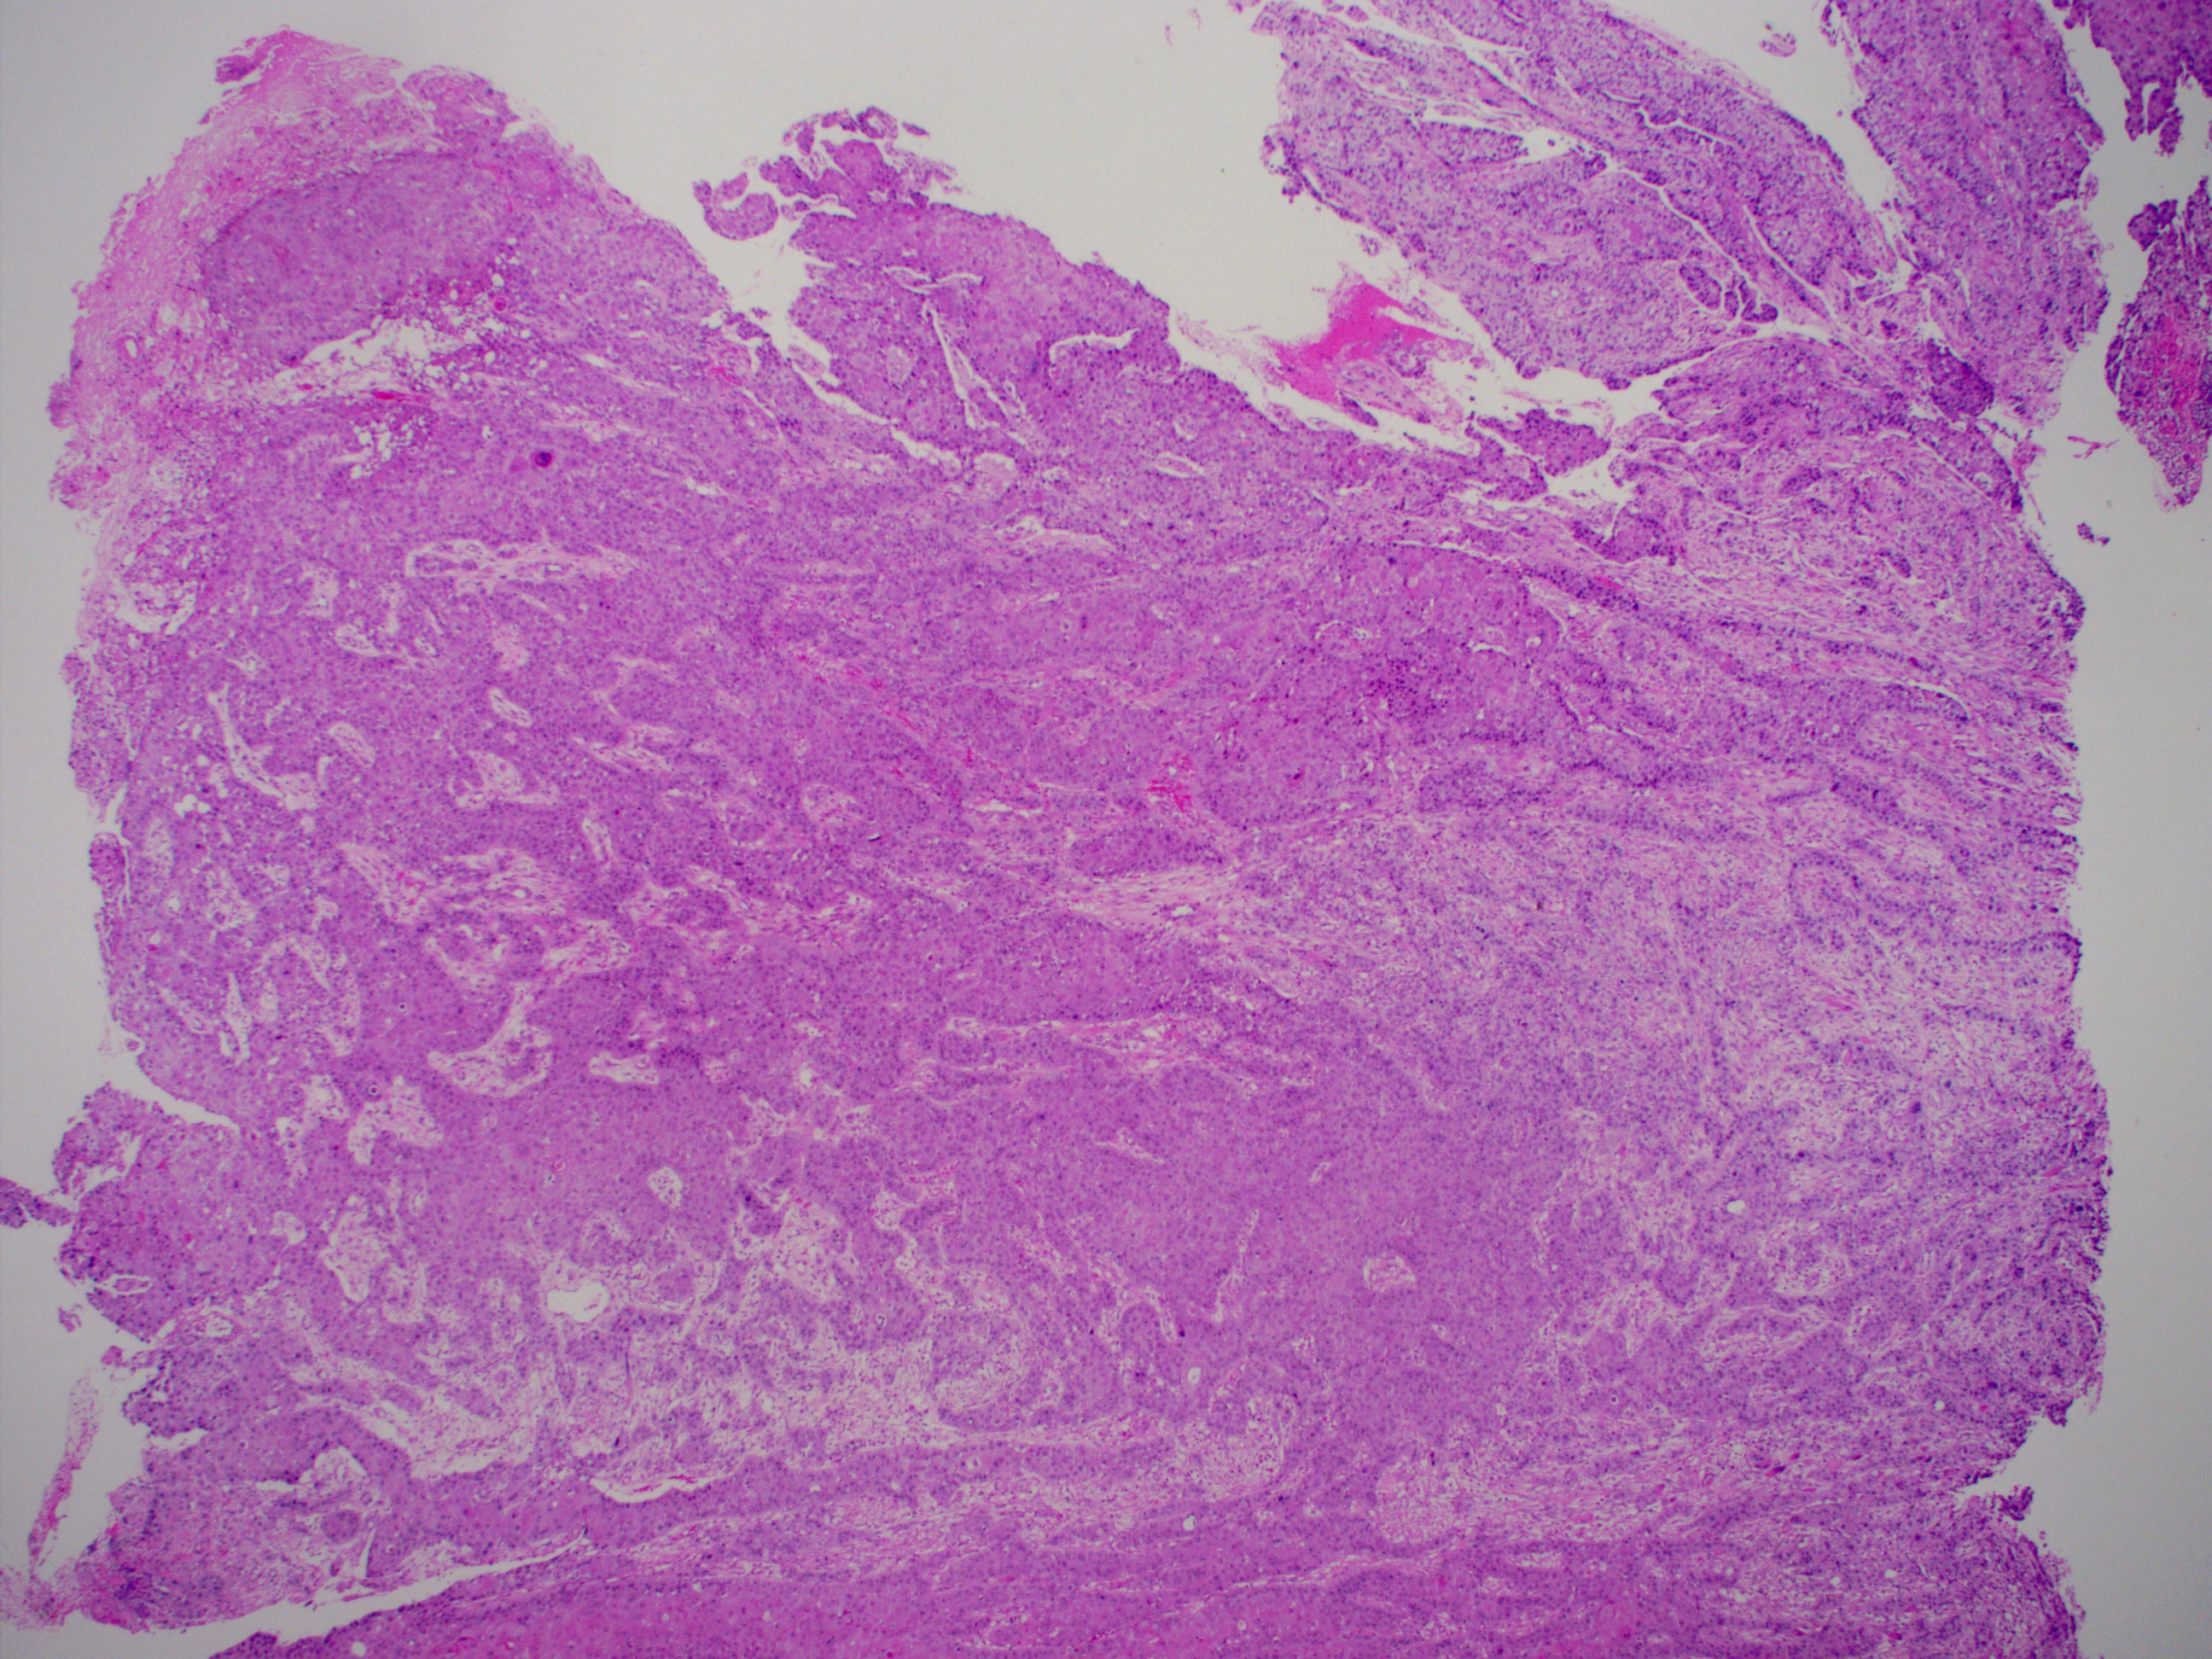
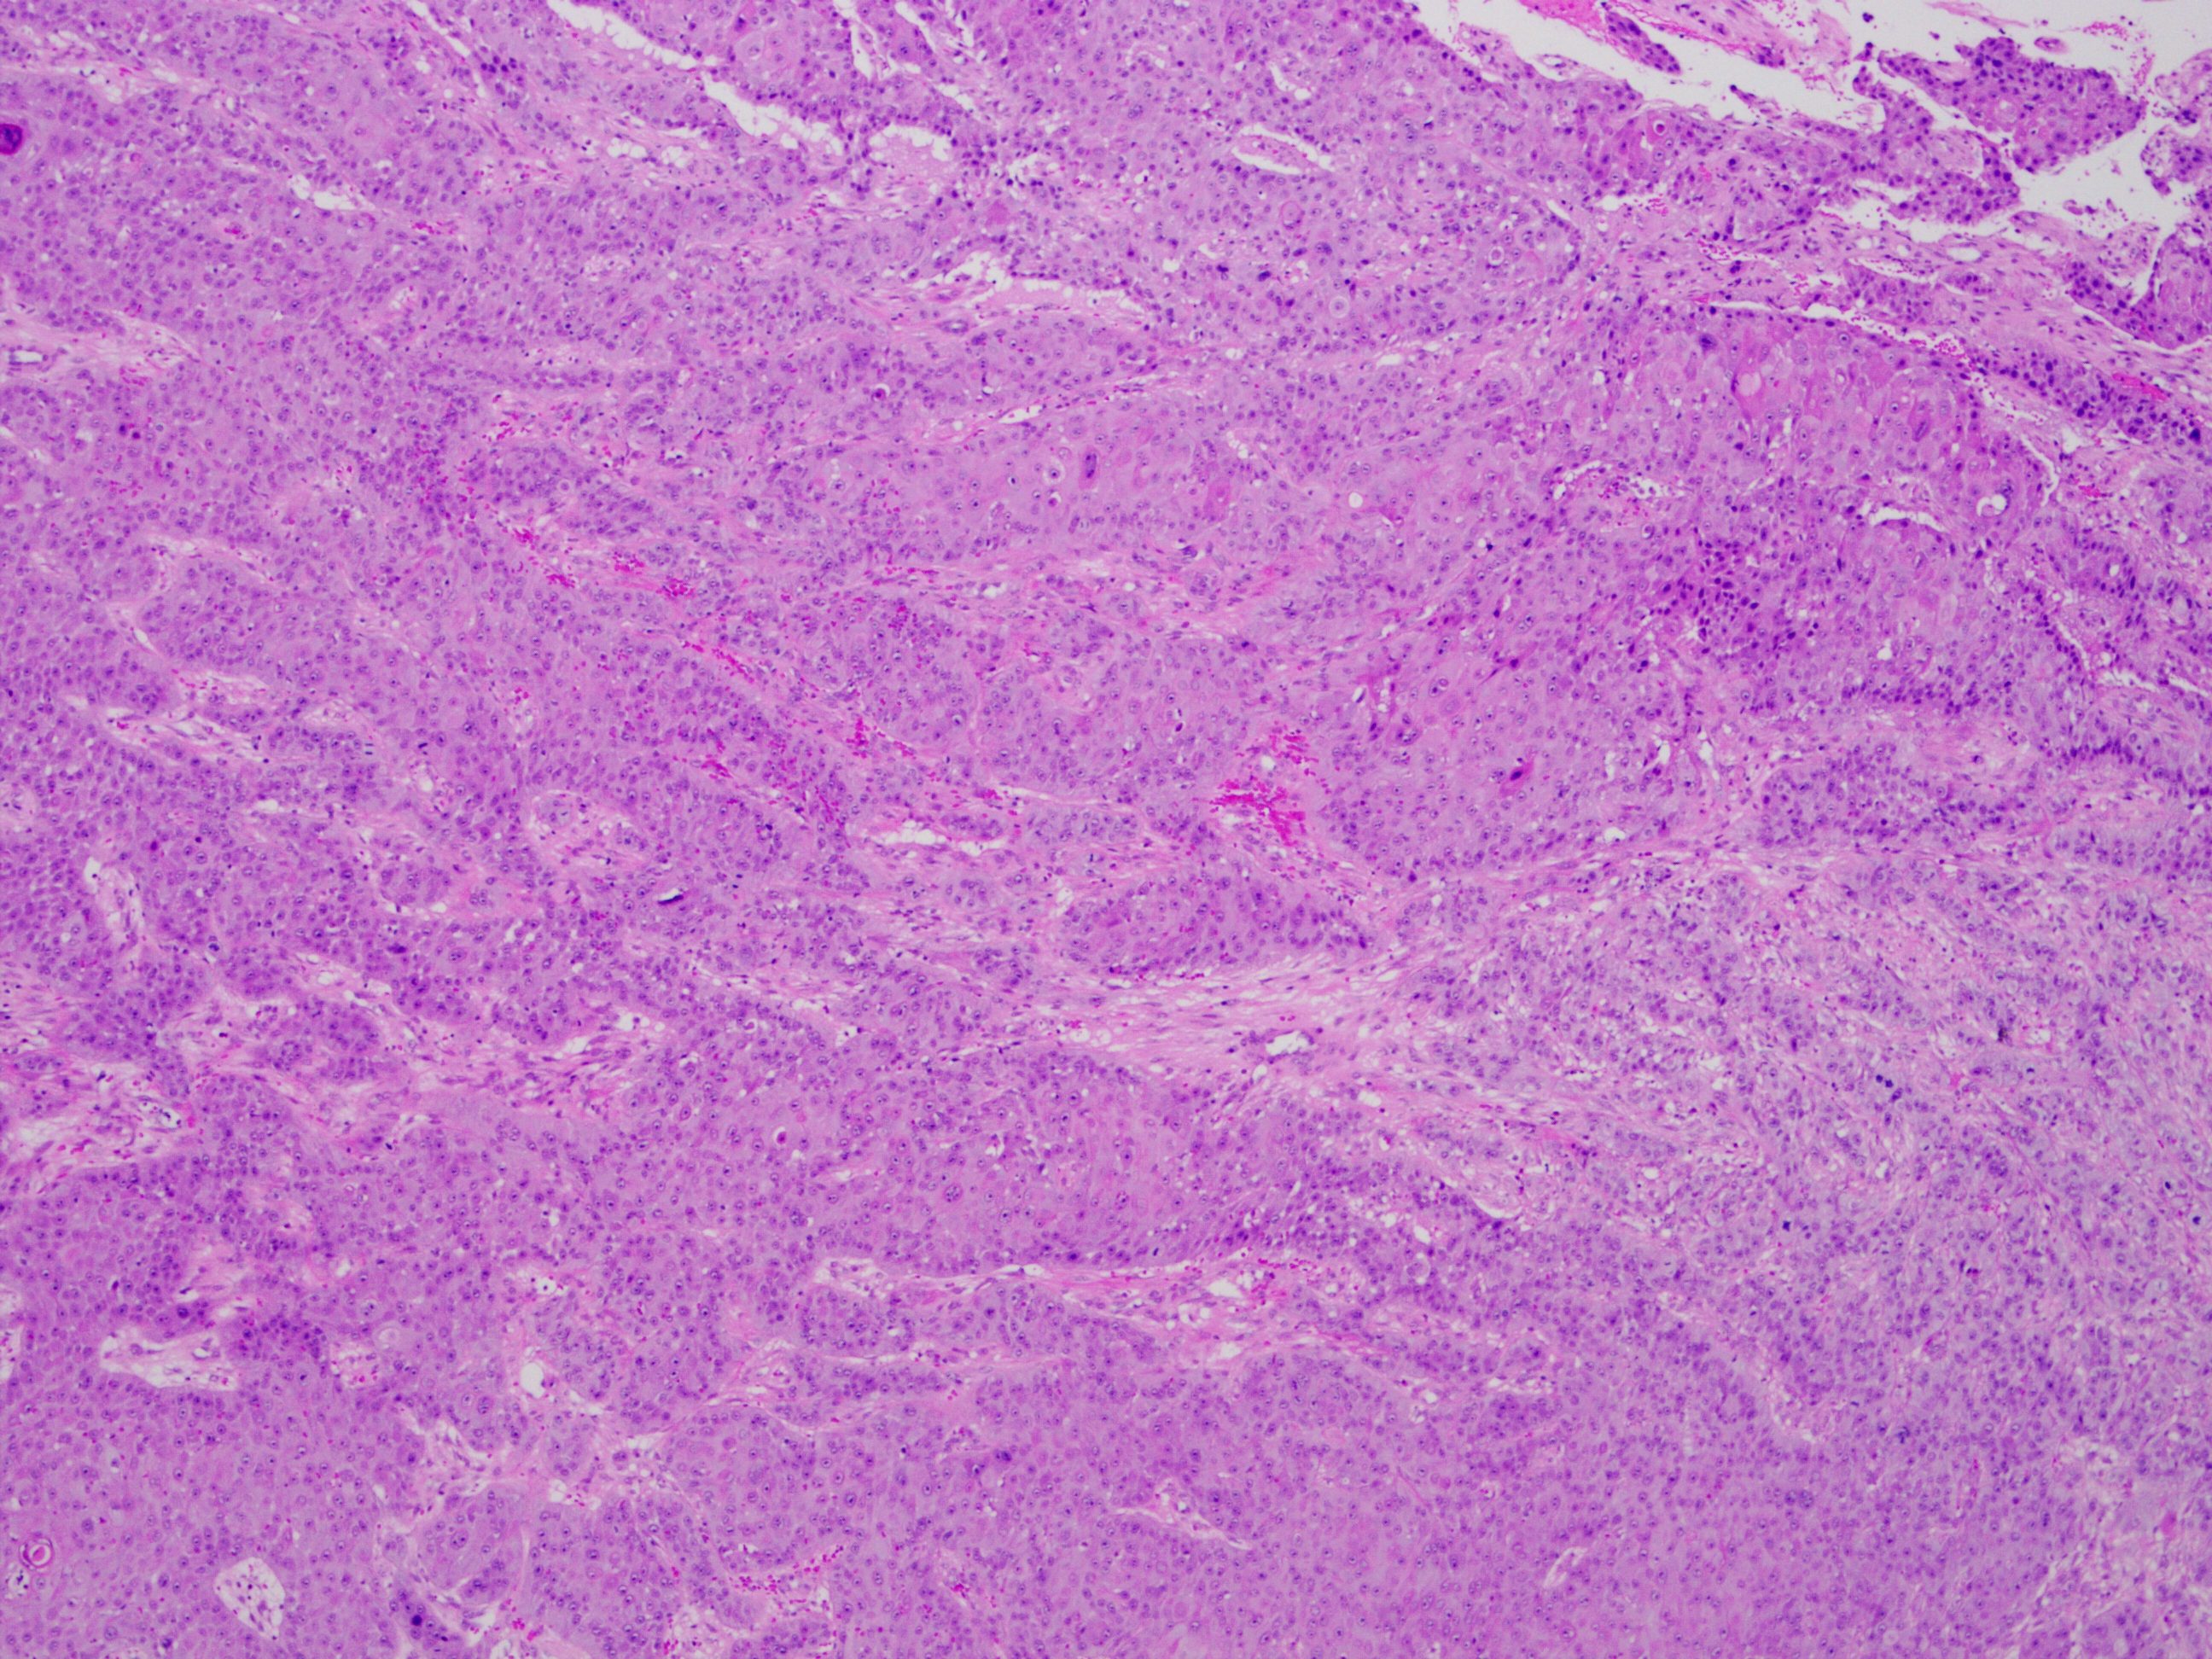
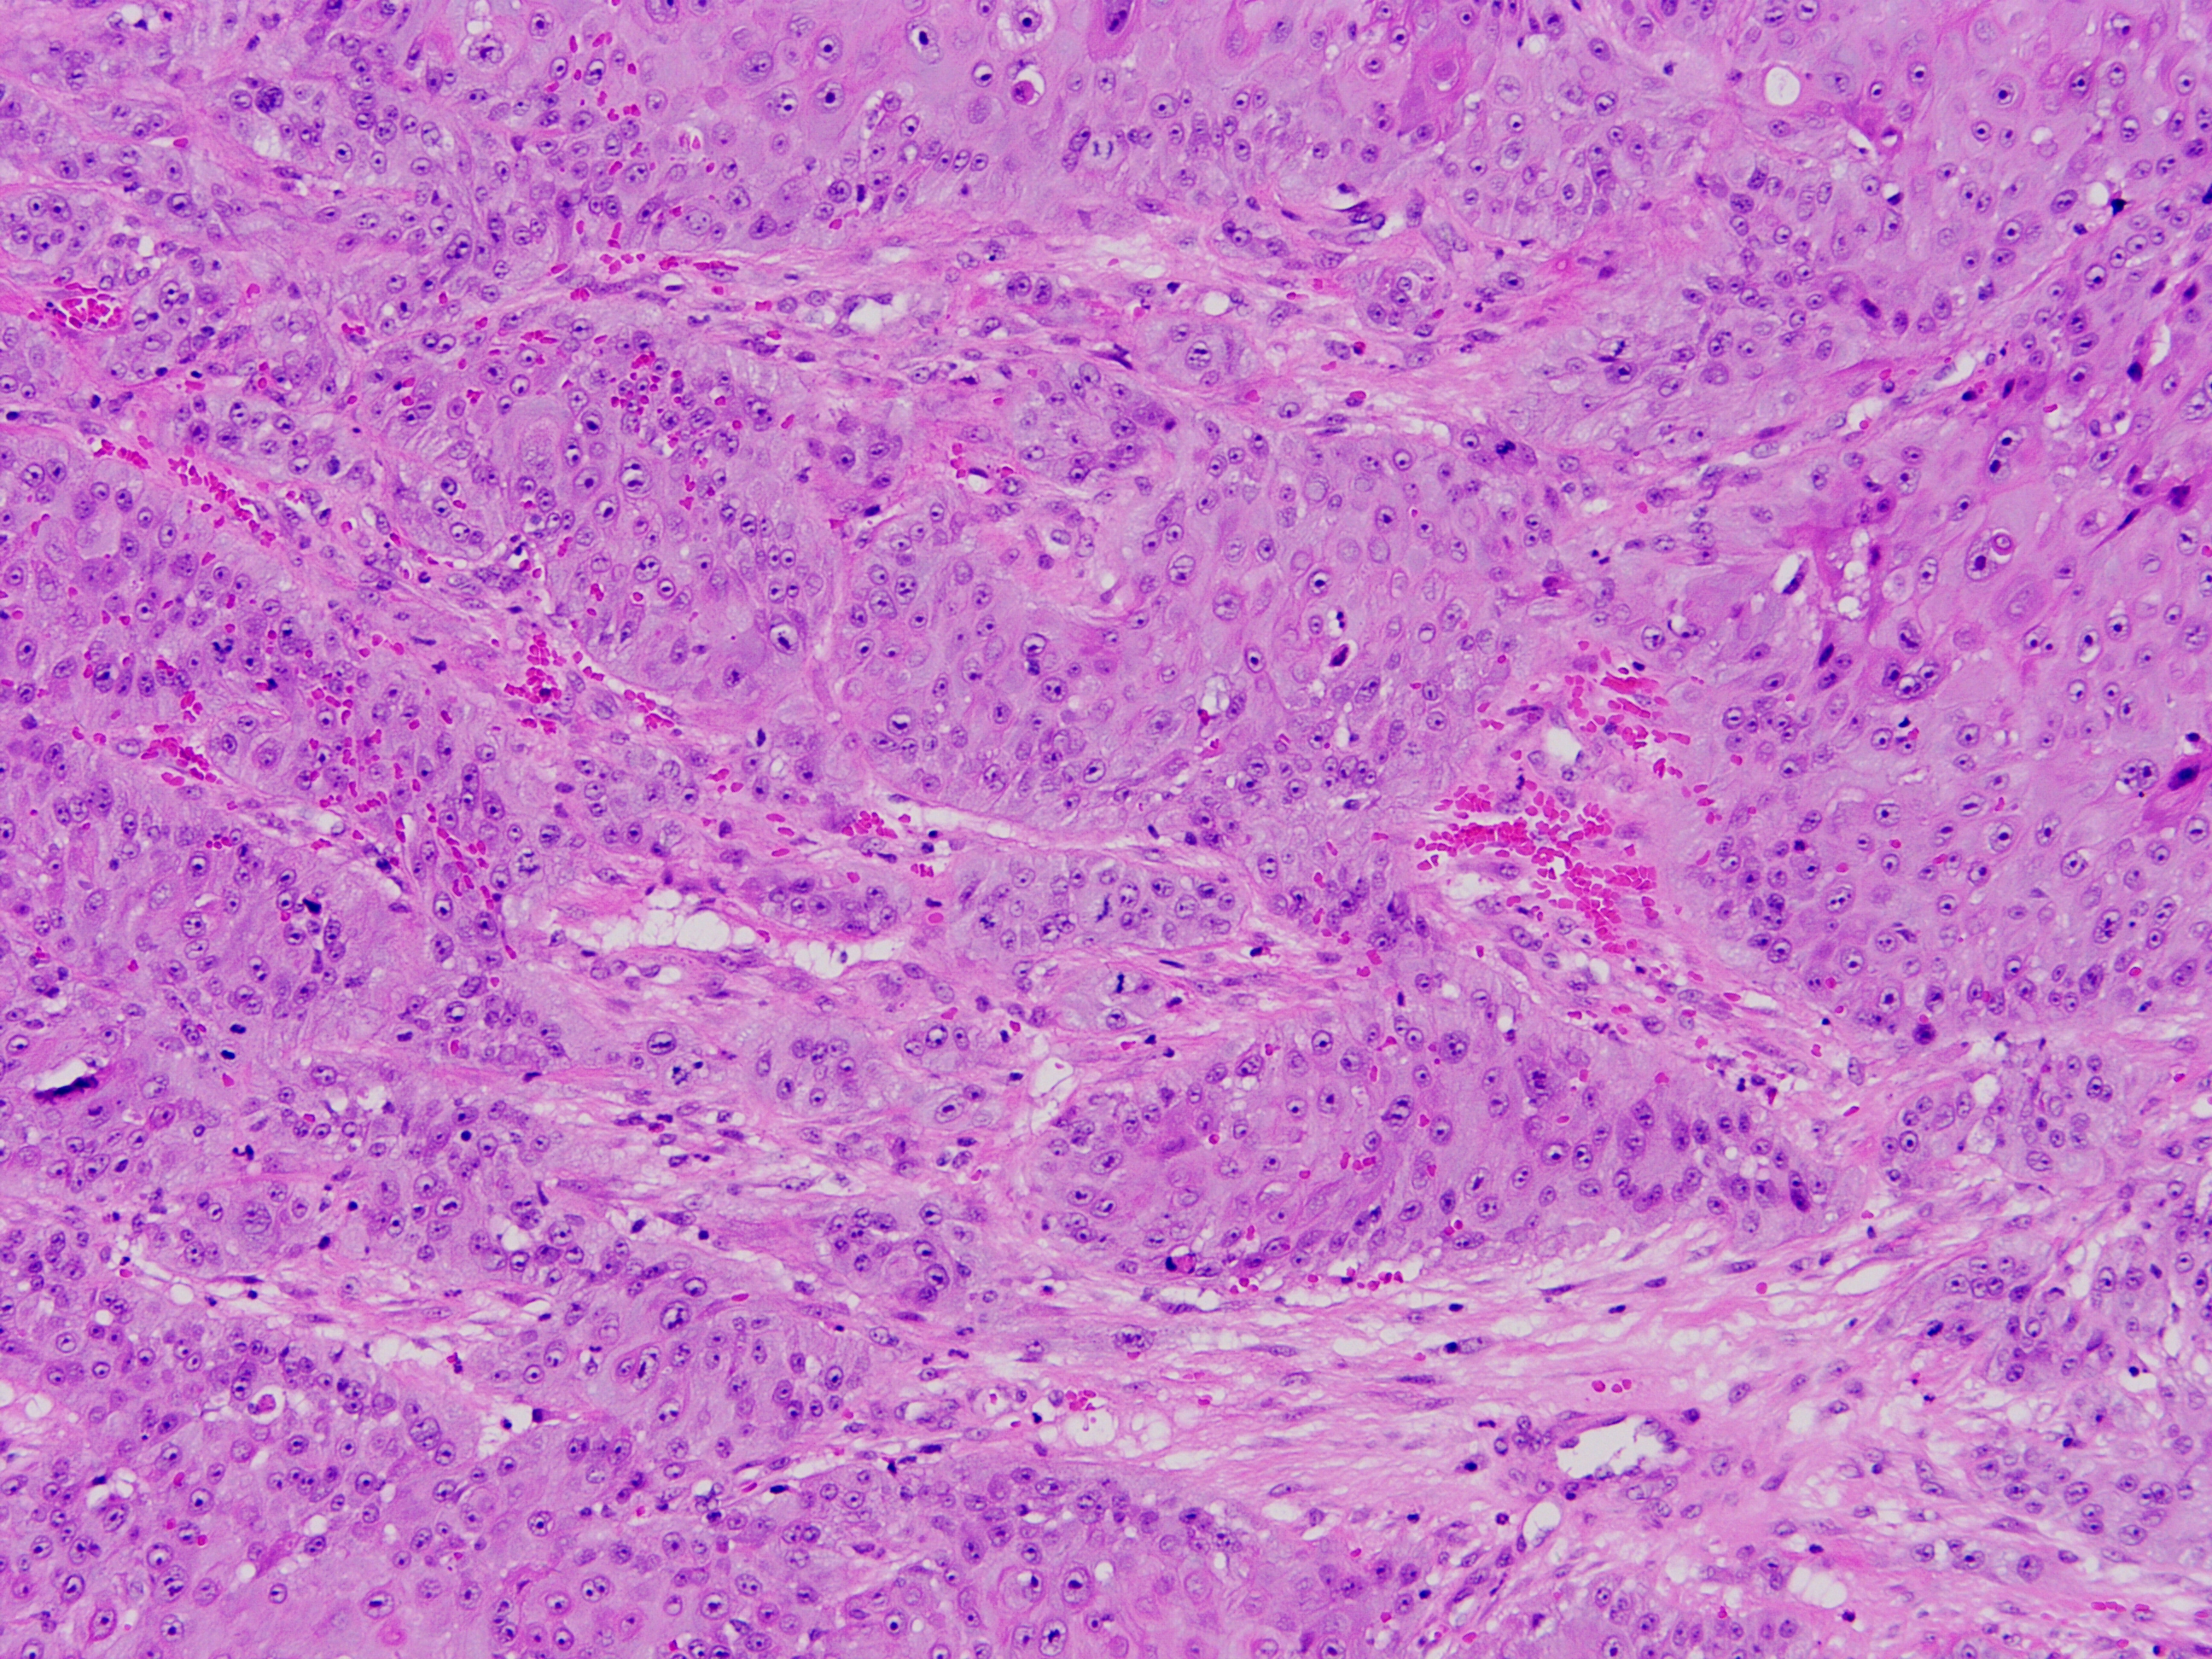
Three views of one area at ×20, ×40 and ×100, in that order: a lesion removed from the tongue, stained with H&E, showing the central part of the tumor.
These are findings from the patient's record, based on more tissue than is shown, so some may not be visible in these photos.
Diagnosis: oral squamous cell carcinoma
Differentiation: well differentiated
Vascular invasion: not noted
Perineural invasion: not noted
Surgical margin: negative